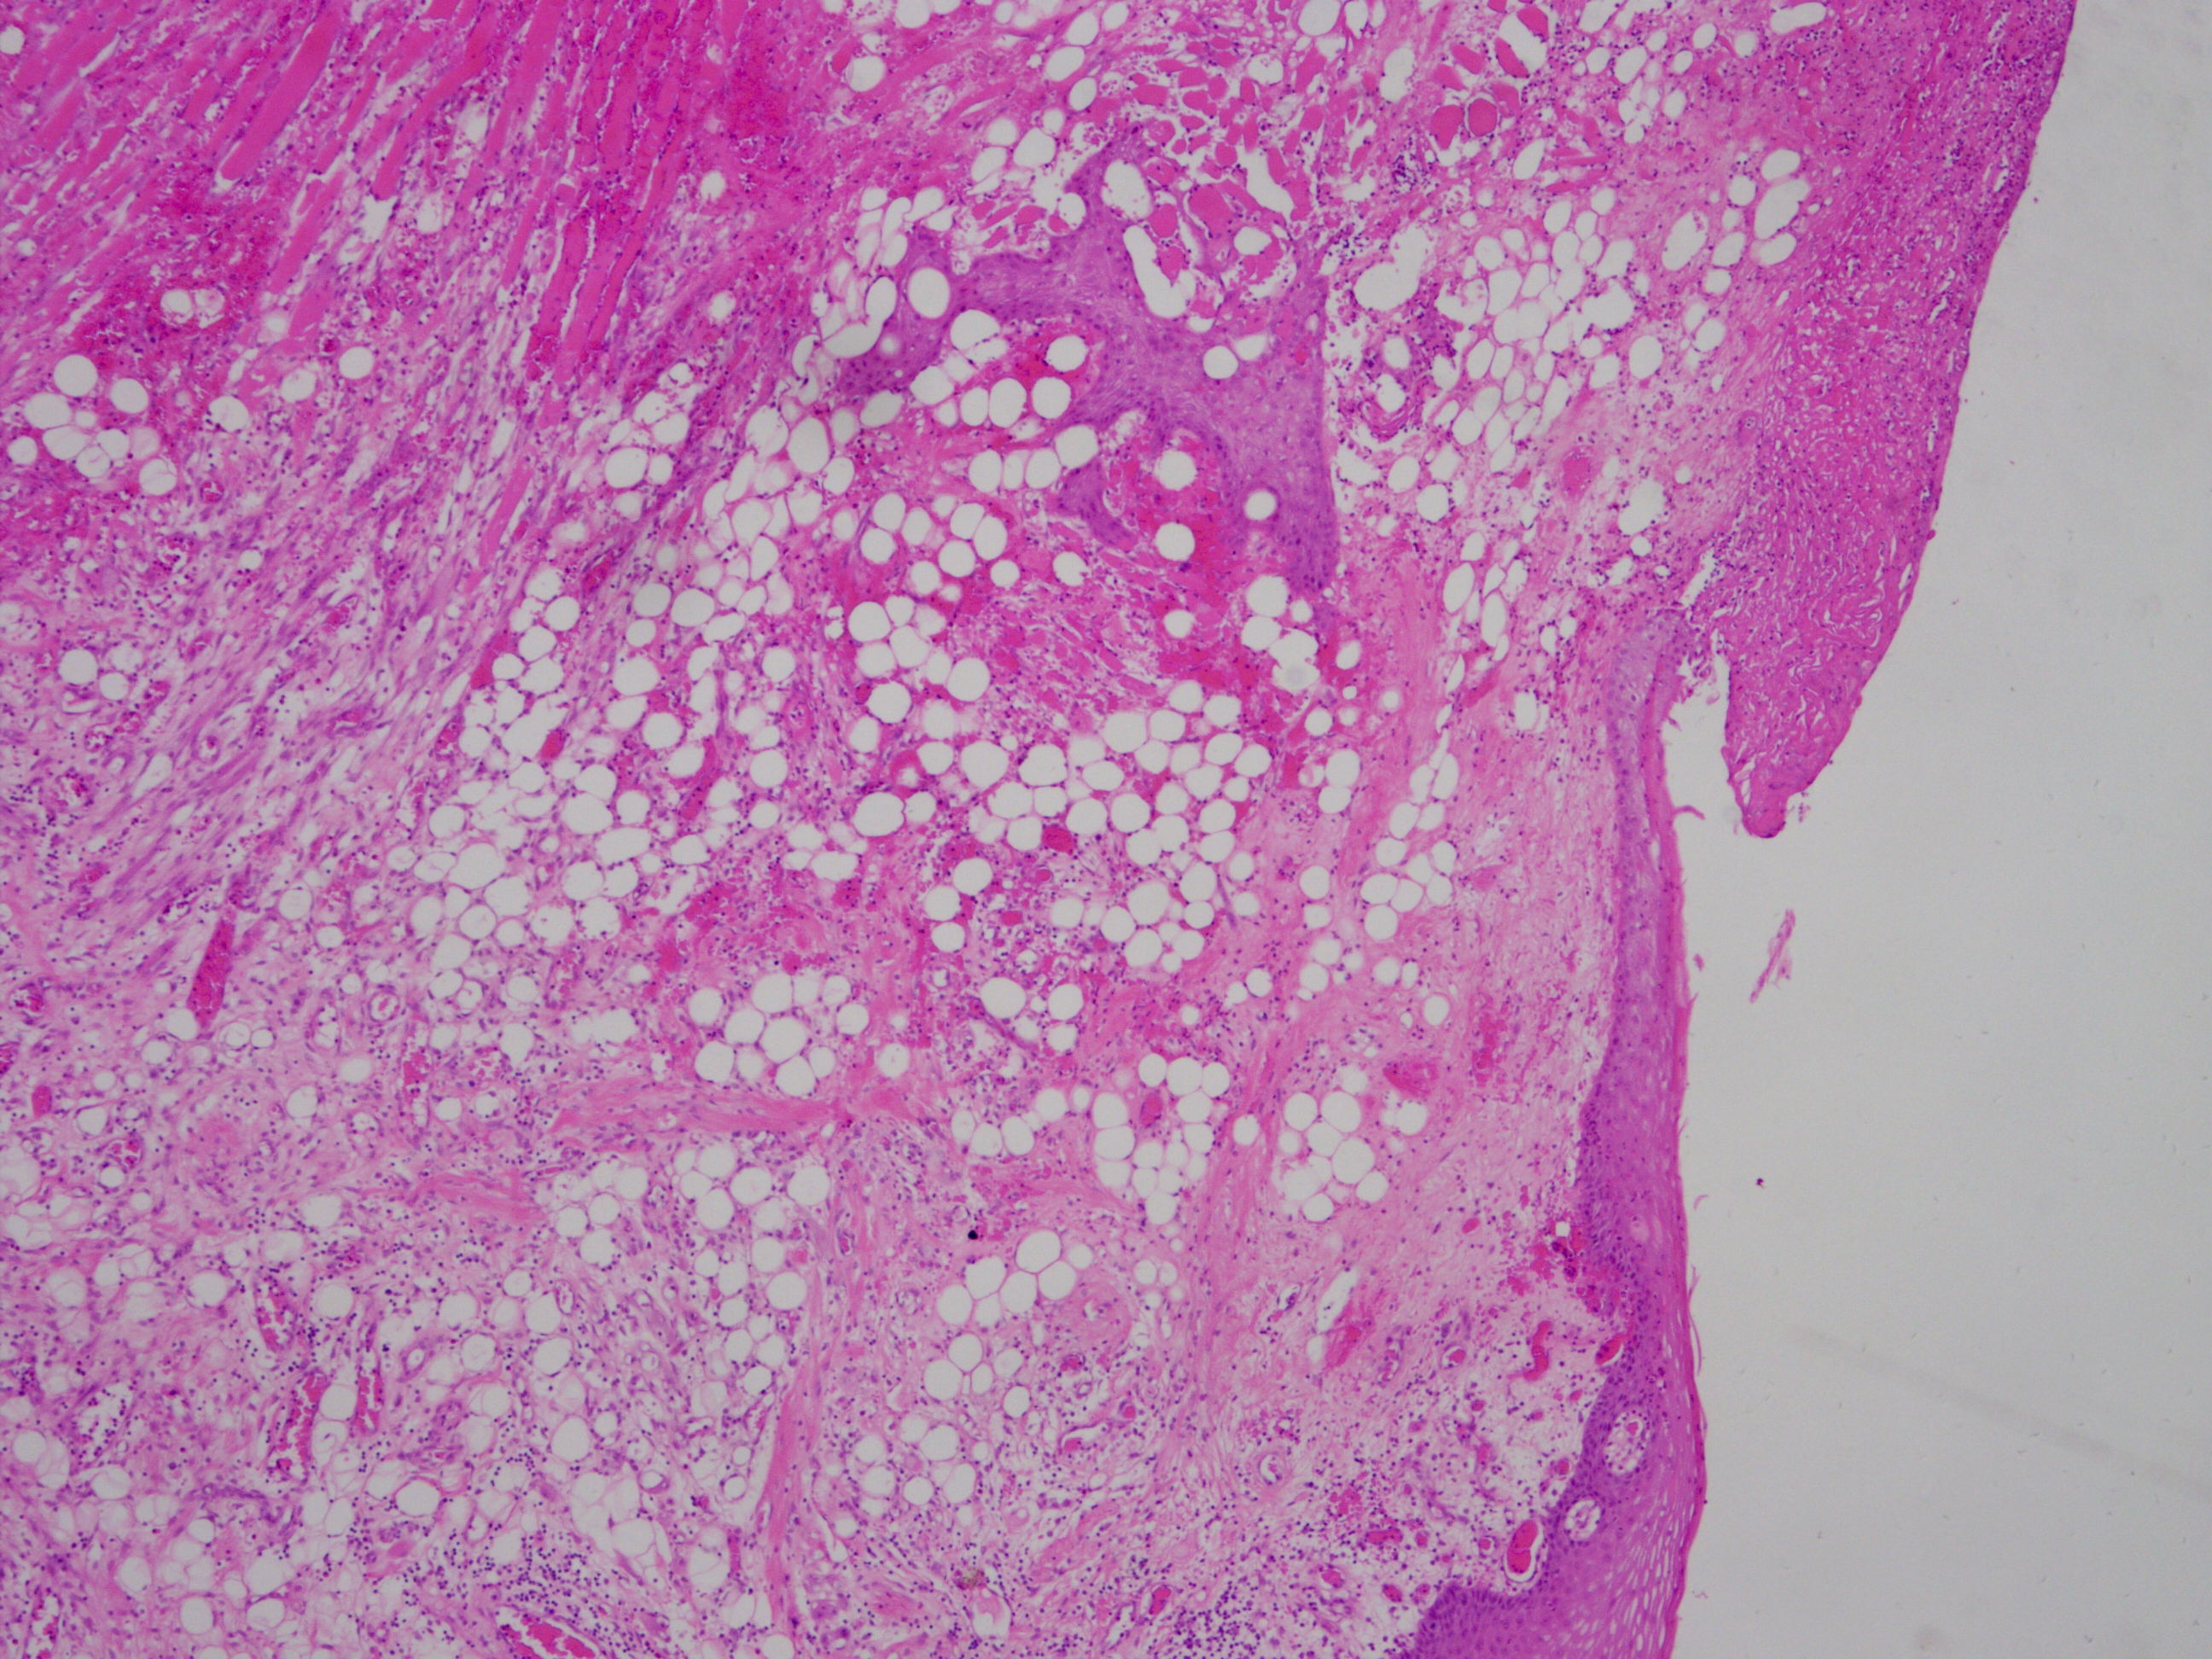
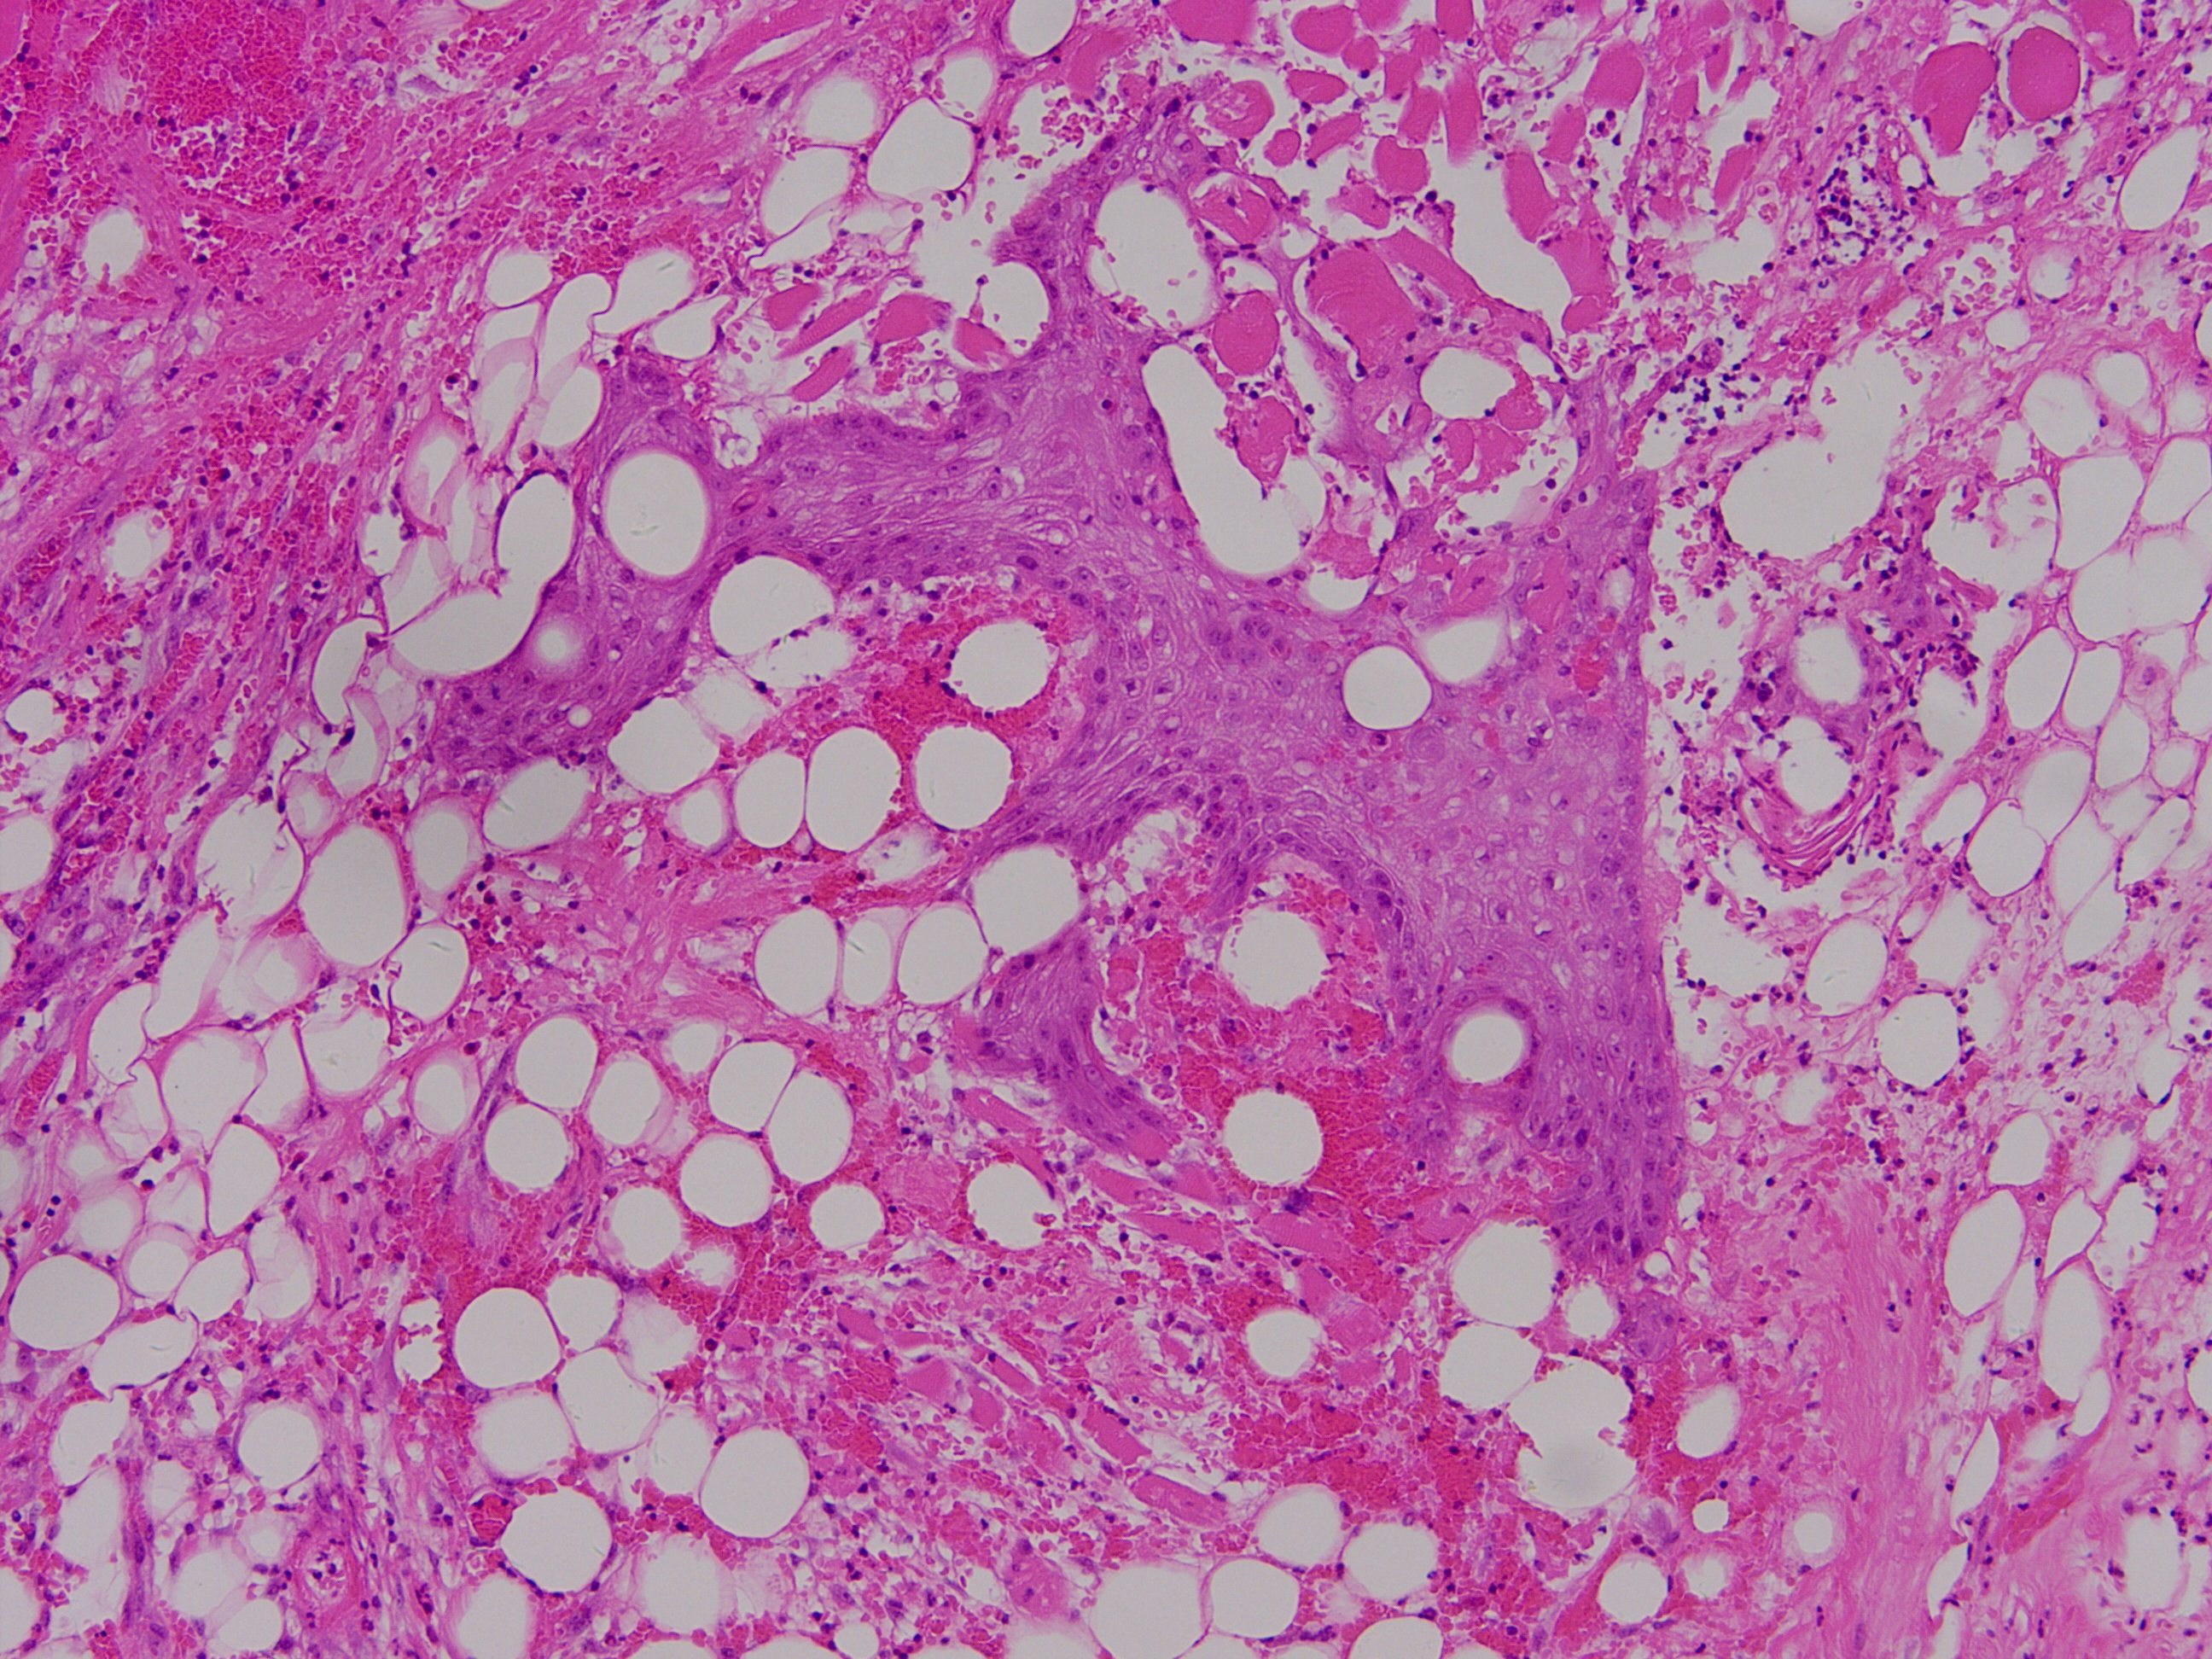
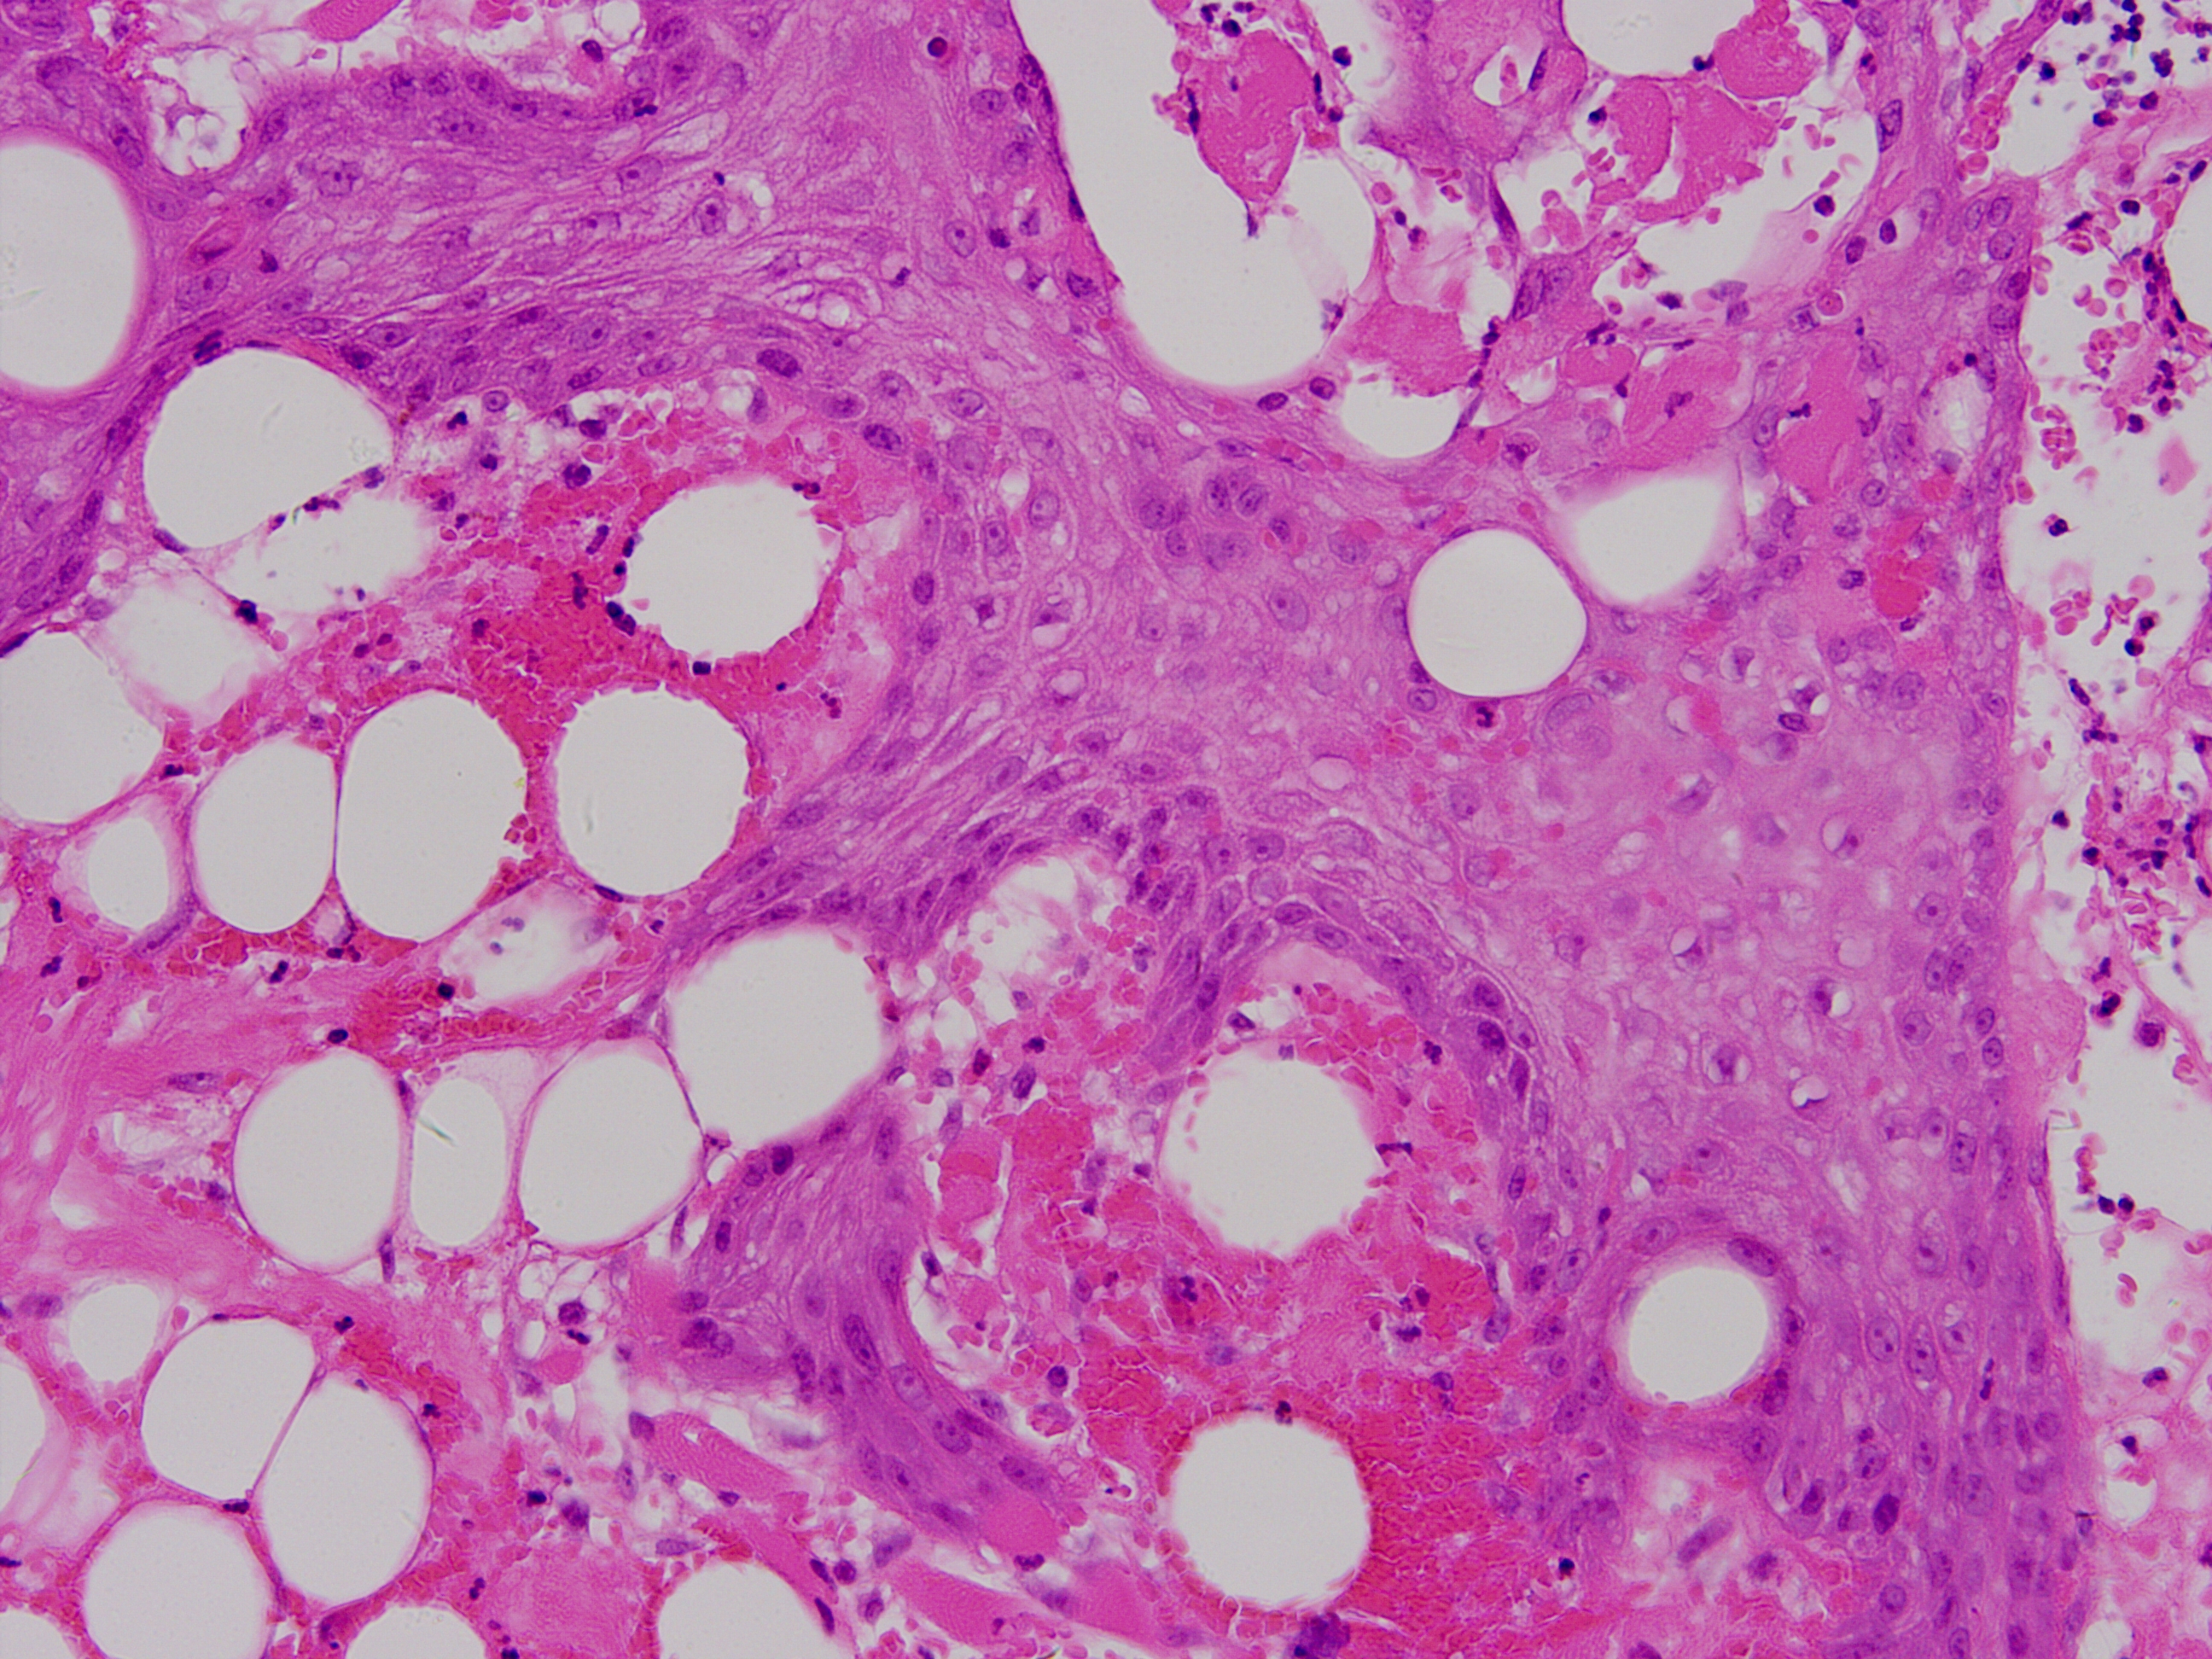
Hematoxylin and eosin section from the tongue, with the tumor photographed through the microscope at ×40, ×100 and ×200, in that order.
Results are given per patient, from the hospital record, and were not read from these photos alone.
The diagnosis is moderately differentiated squamous cell carcinoma (G2). The record shows no perineural invasion, vascular invasion or metastasis to head and neck lymph nodes. The record gives the resection margin as clear of tumor.